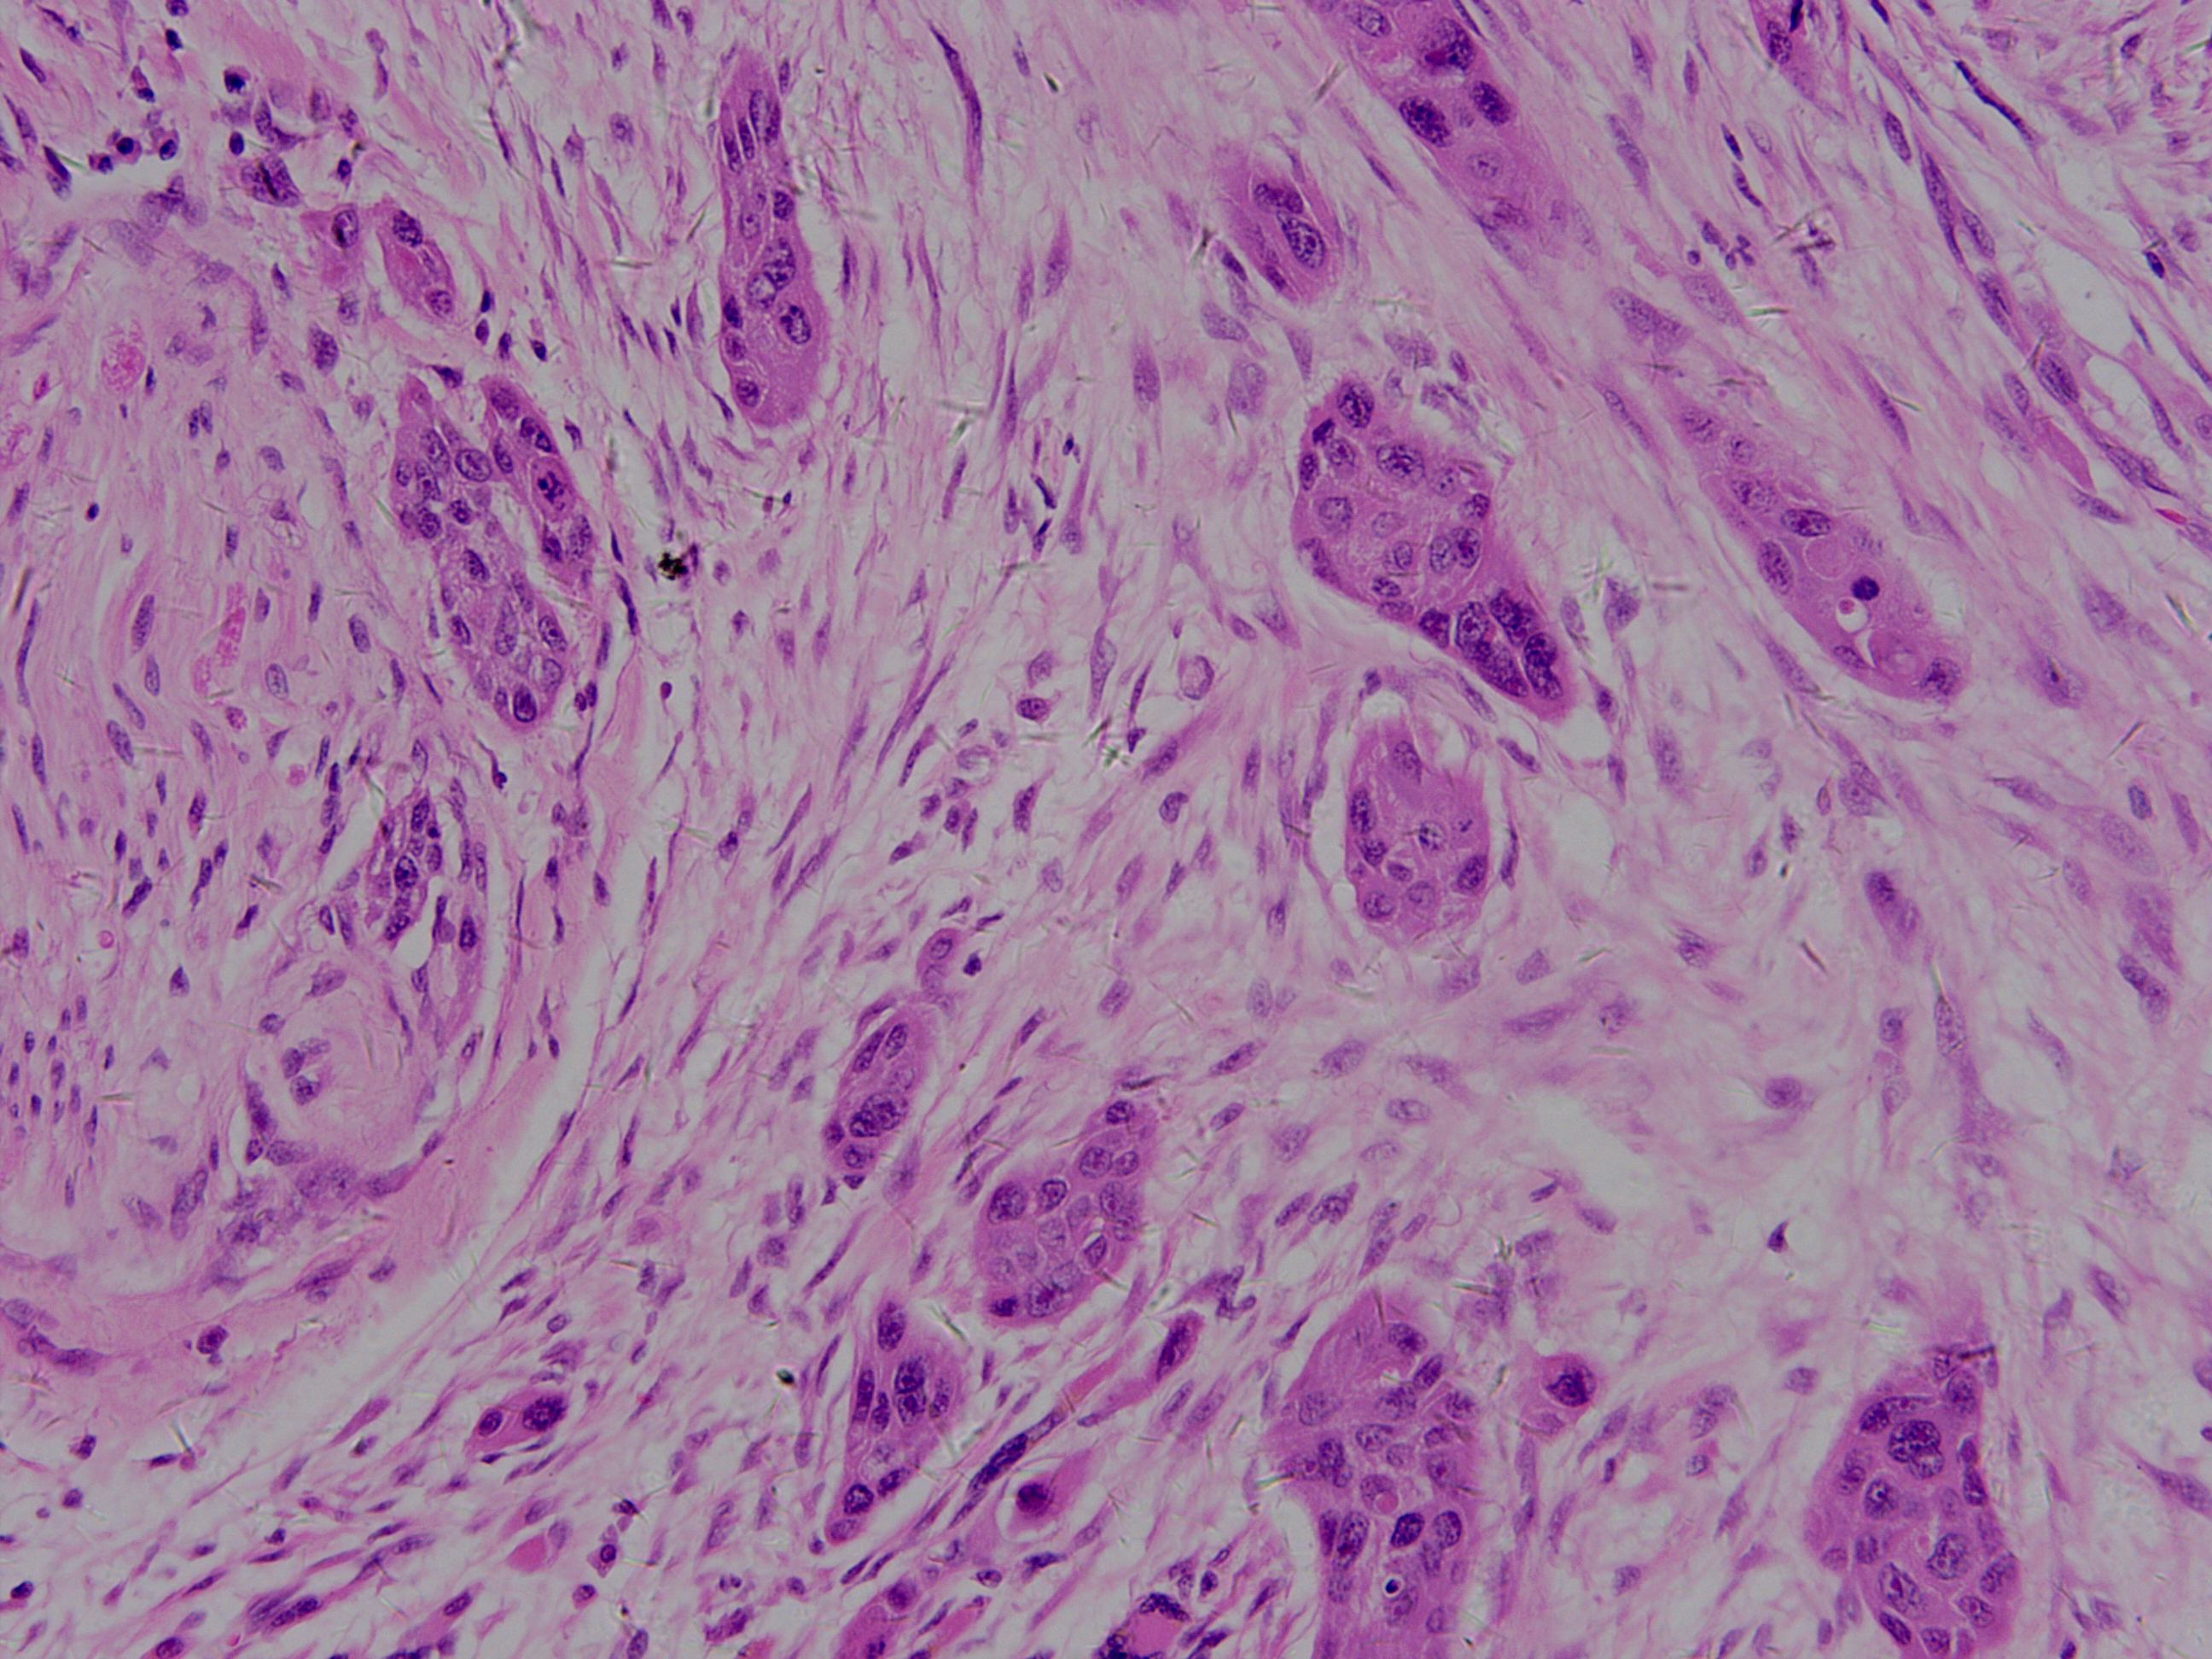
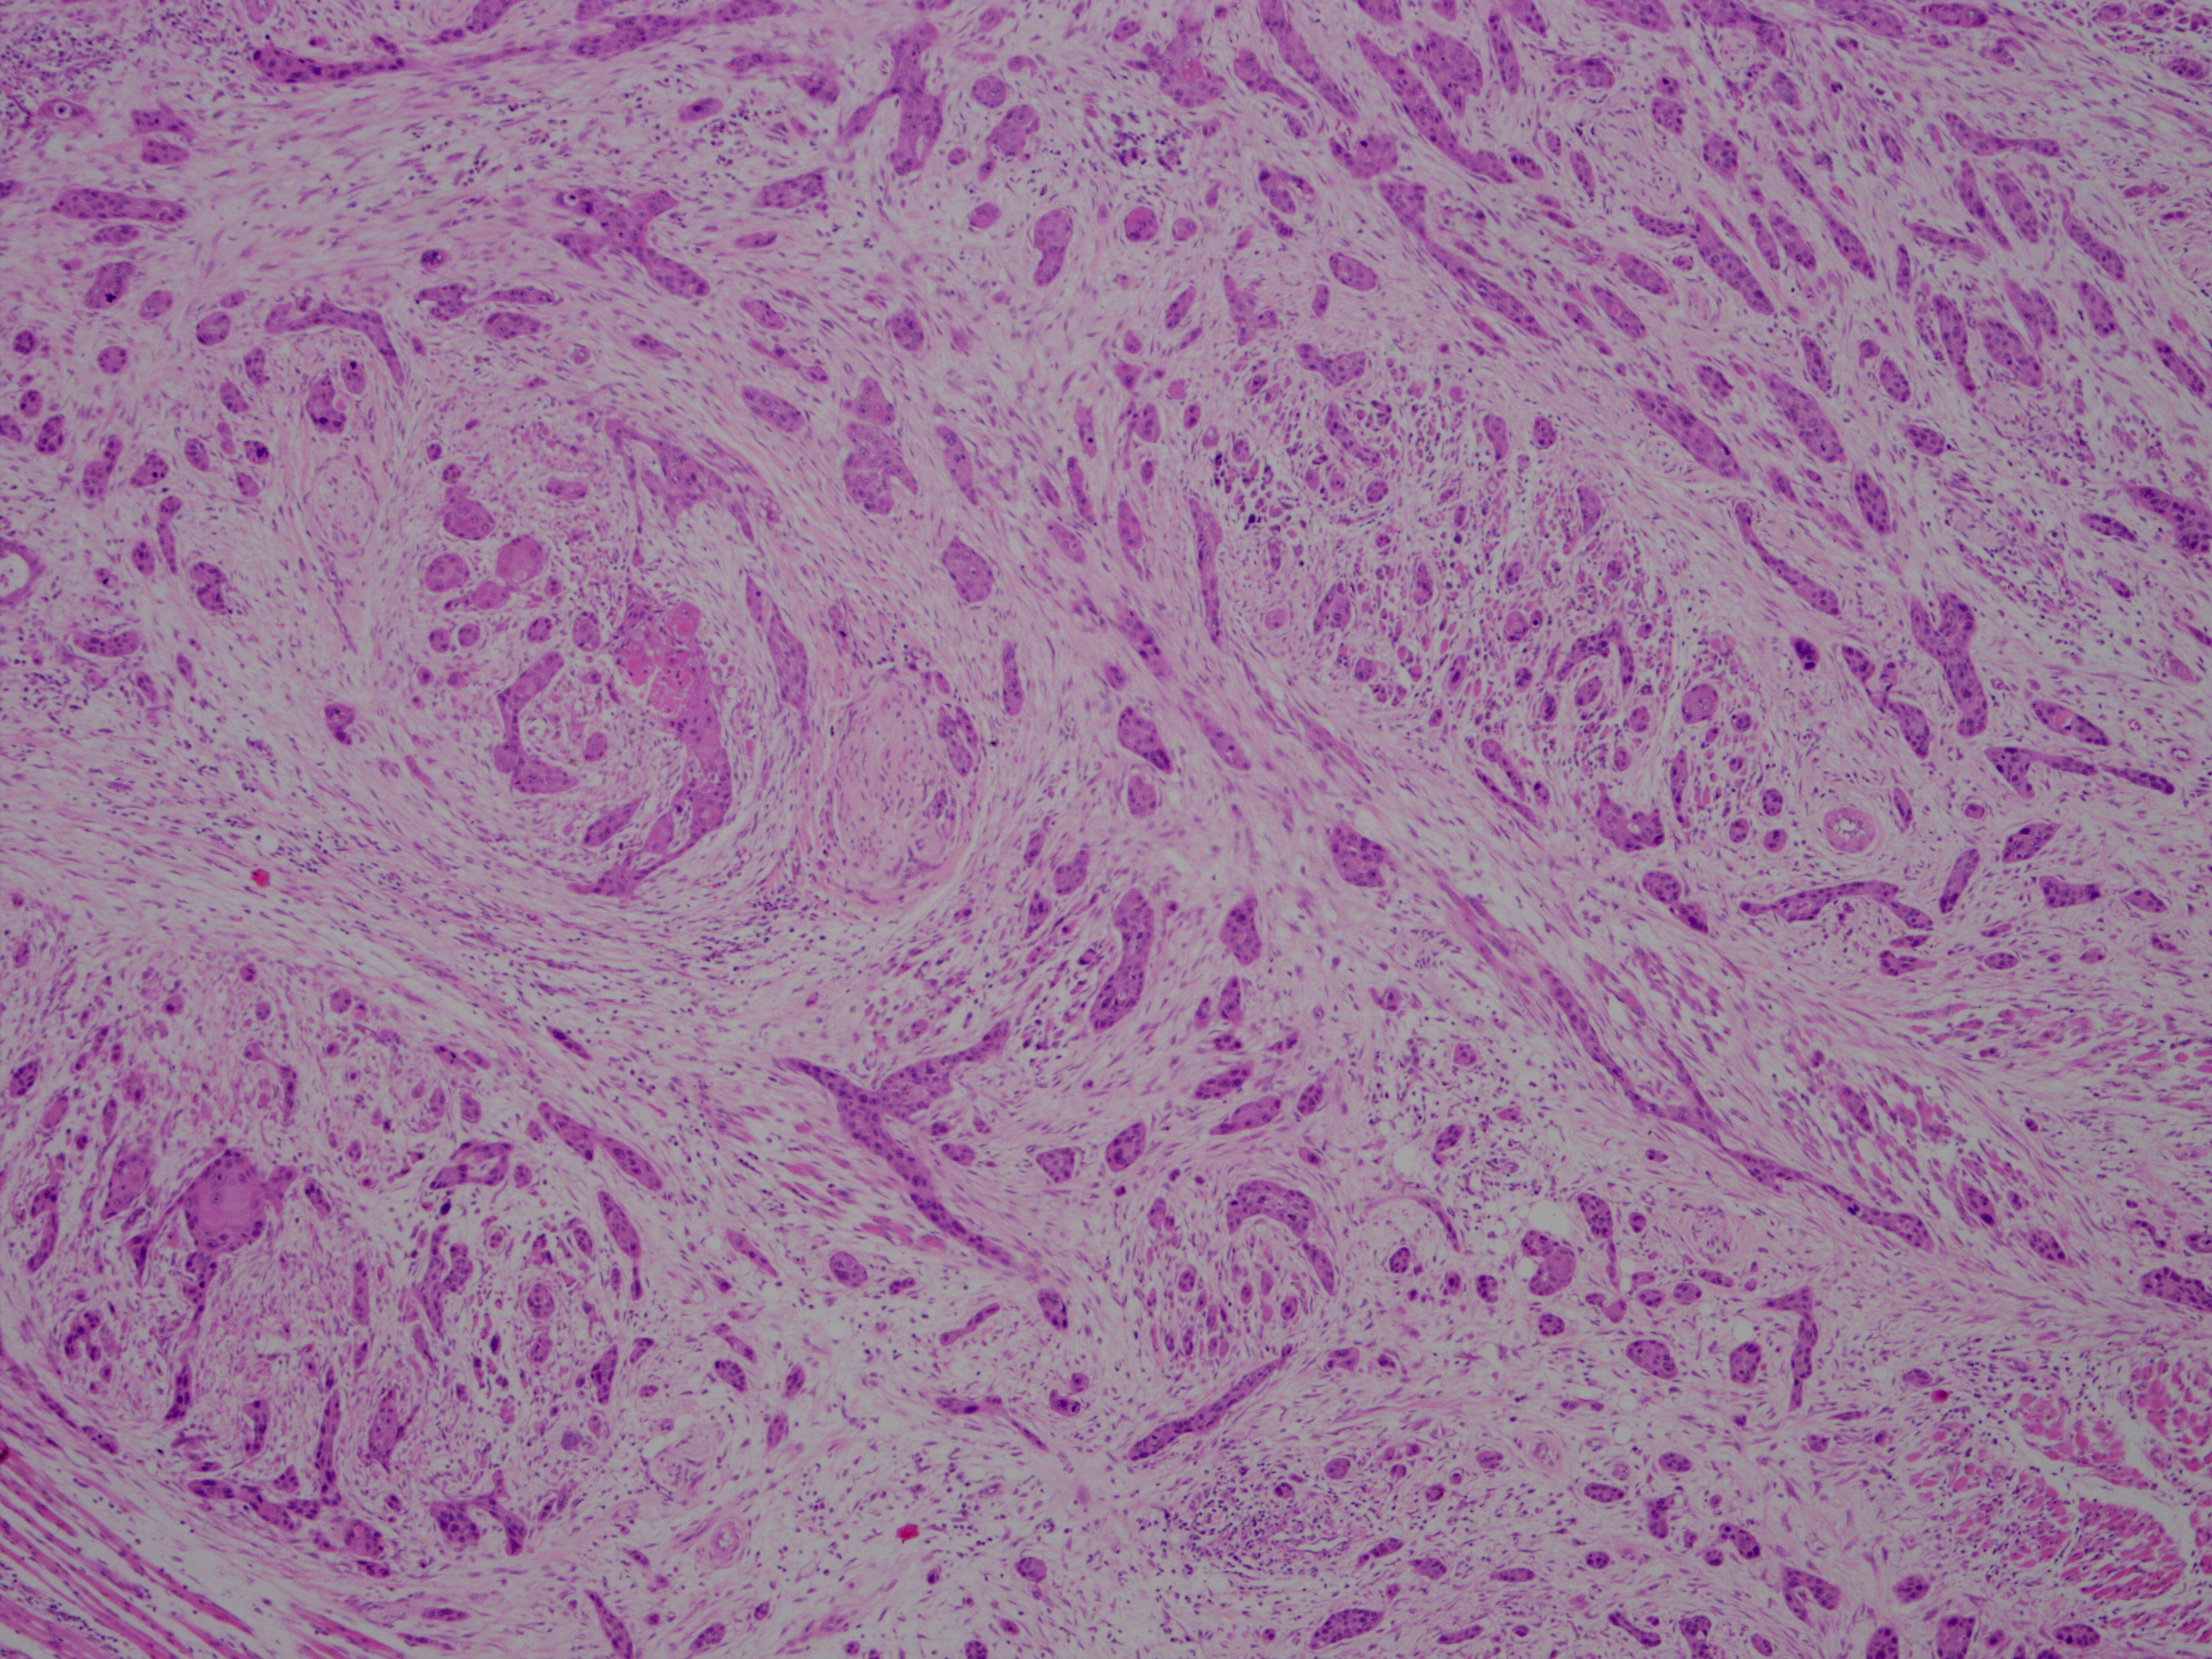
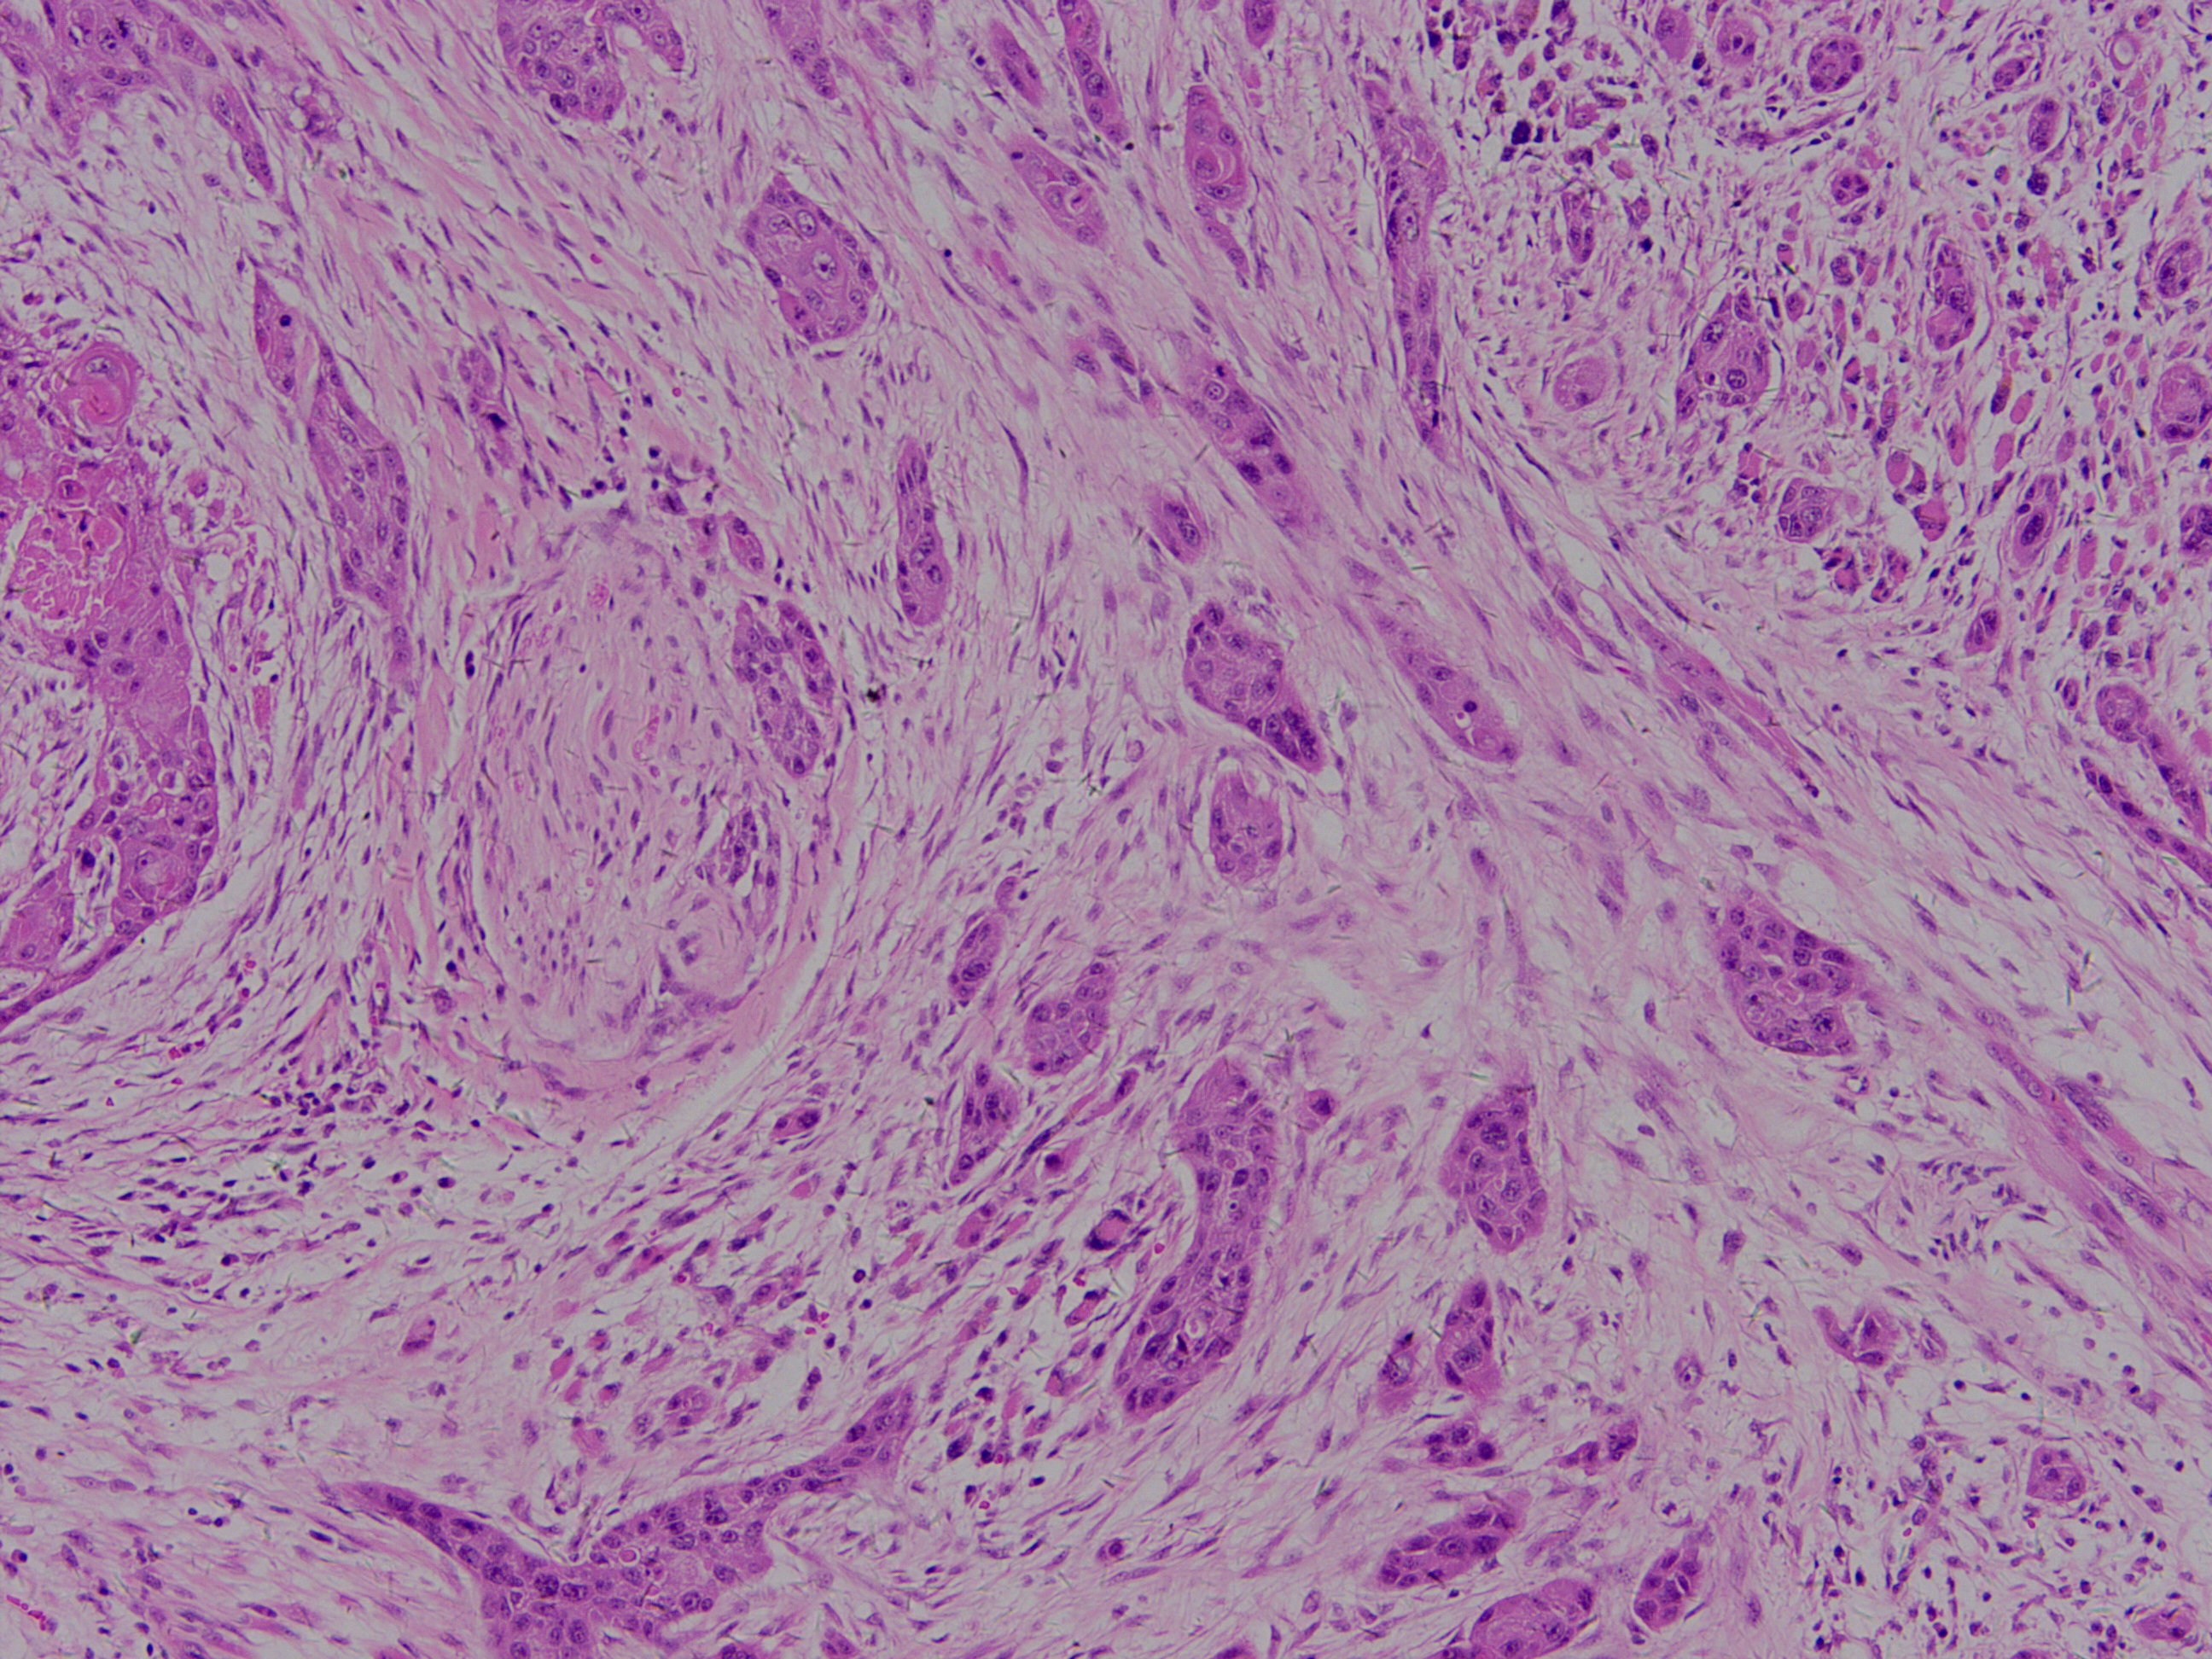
Three microscope photos at ×200, ×40 and ×100, in that order: a lesion removed from the tongue, stained with H&E, showing the tumor.
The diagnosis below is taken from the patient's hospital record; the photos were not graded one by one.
Pathology gave a diagnosis of poorly differentiated oral squamous cell carcinoma.